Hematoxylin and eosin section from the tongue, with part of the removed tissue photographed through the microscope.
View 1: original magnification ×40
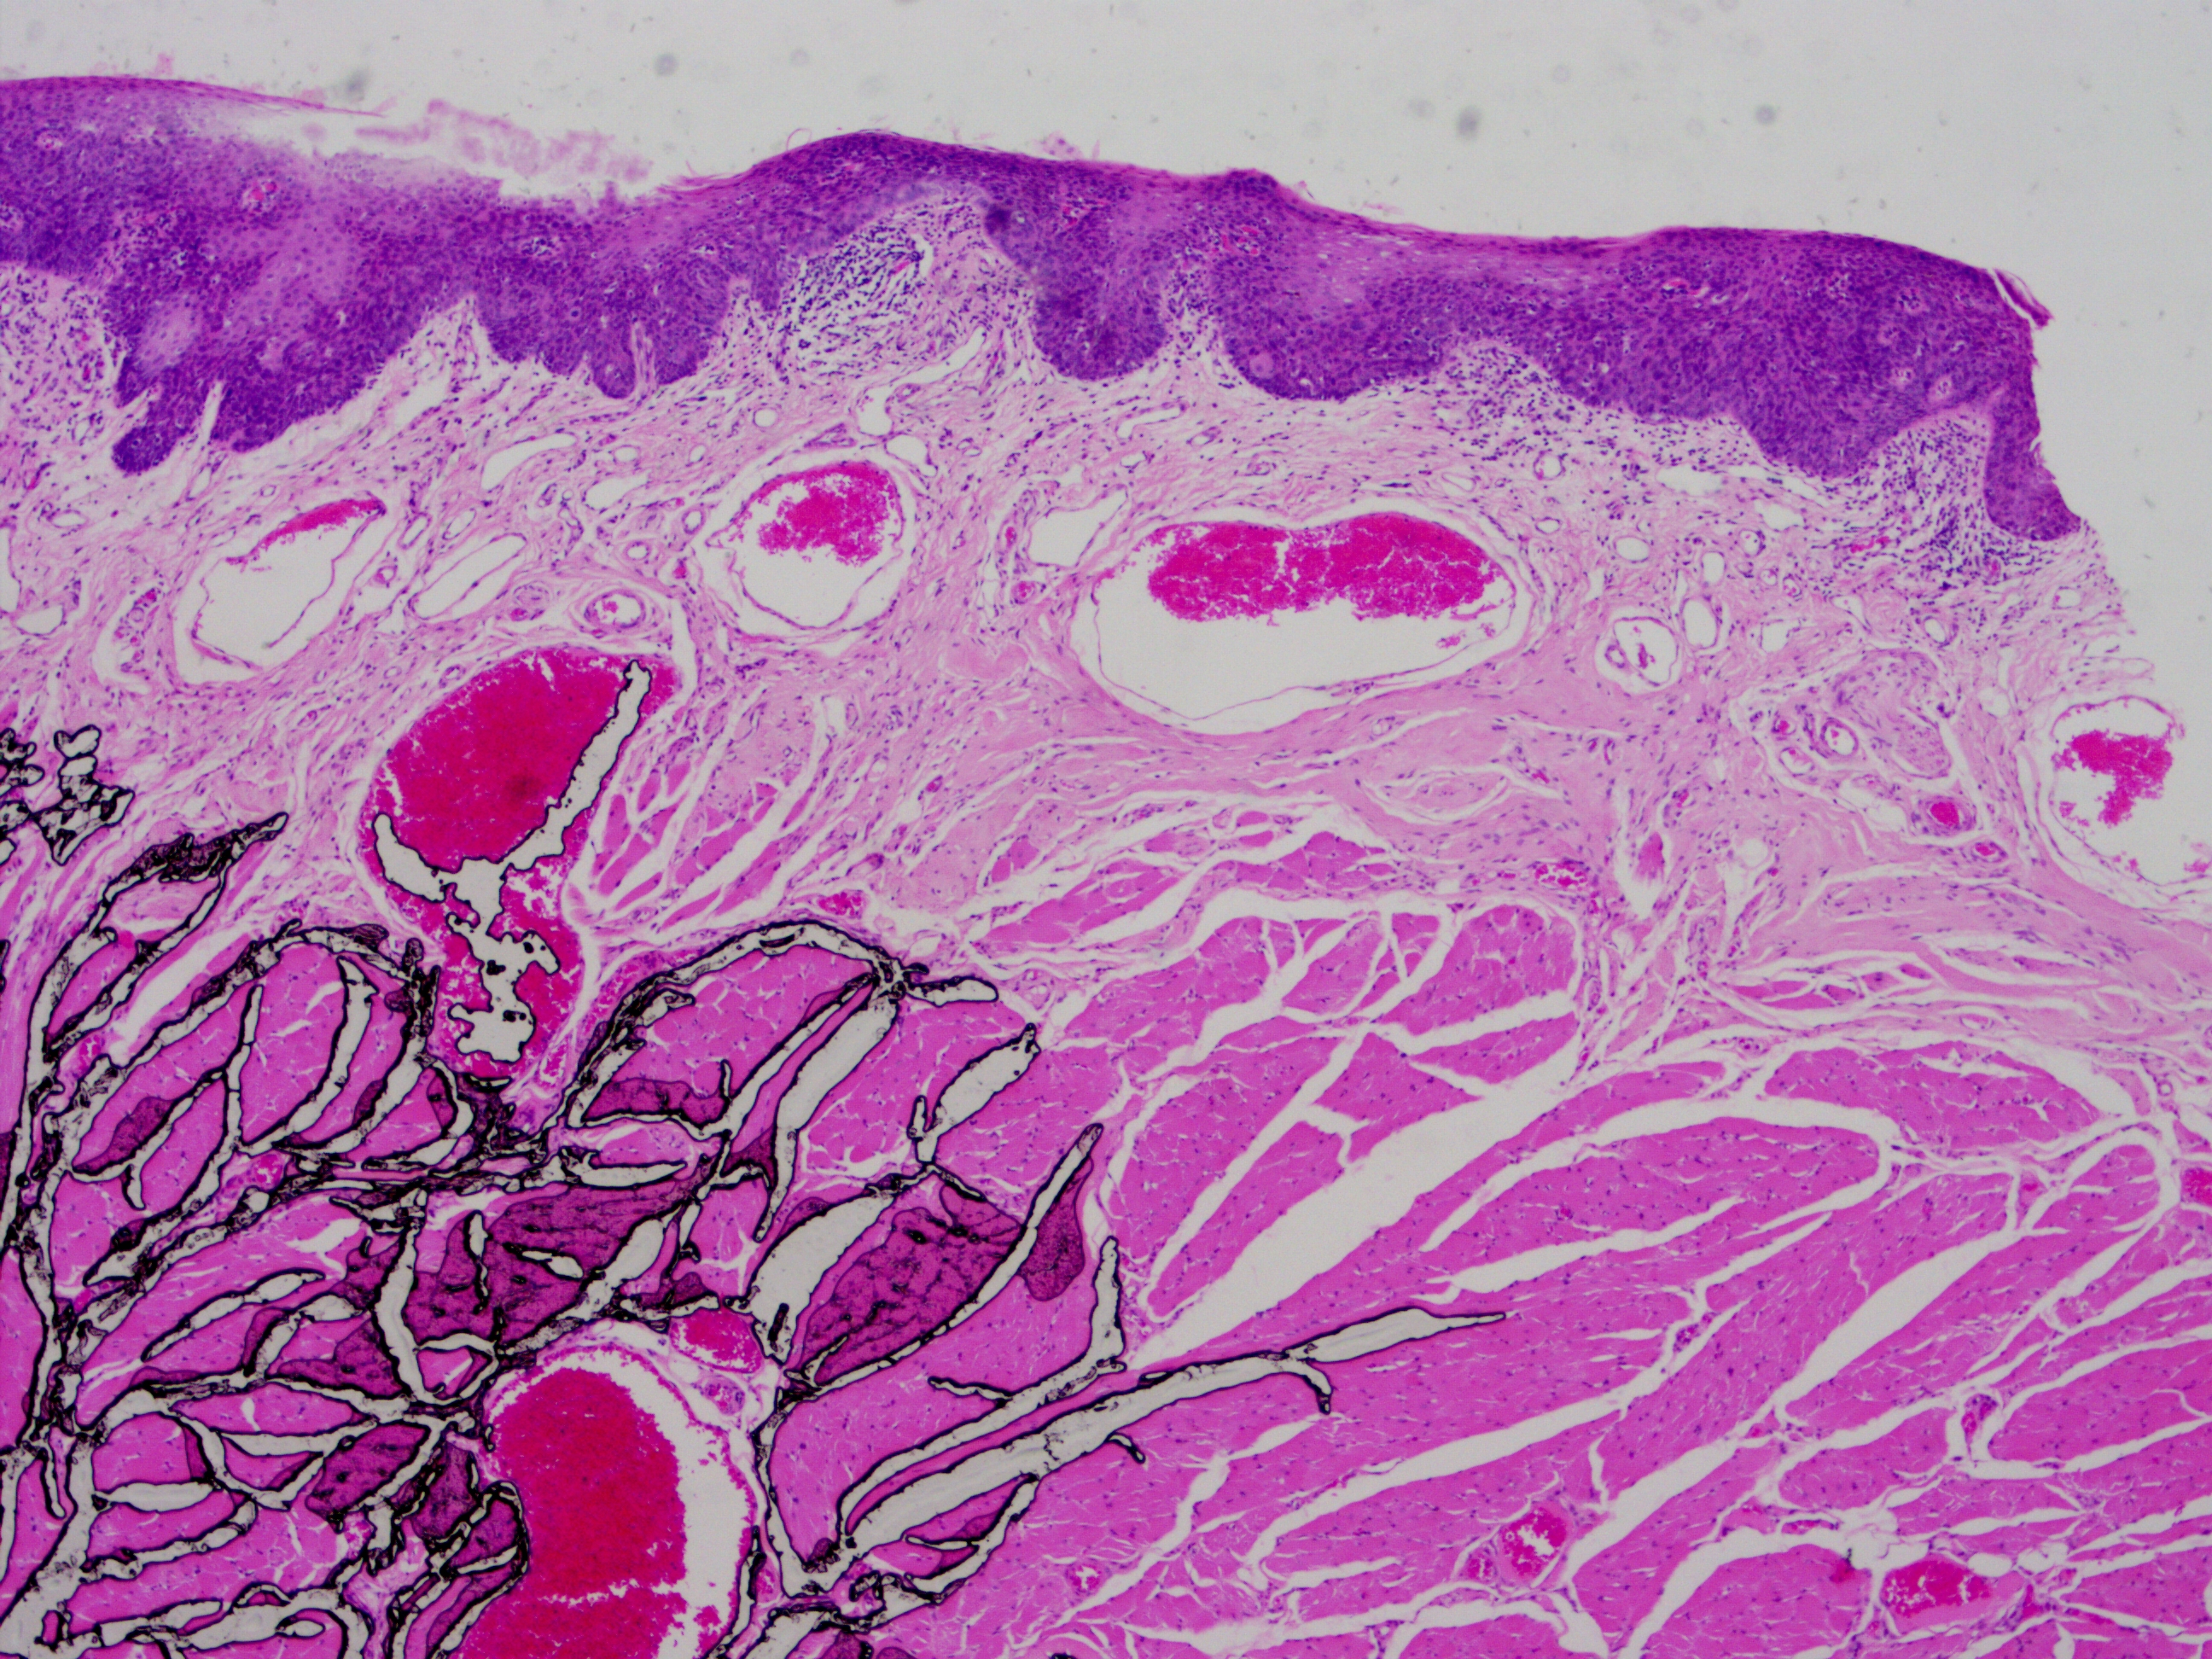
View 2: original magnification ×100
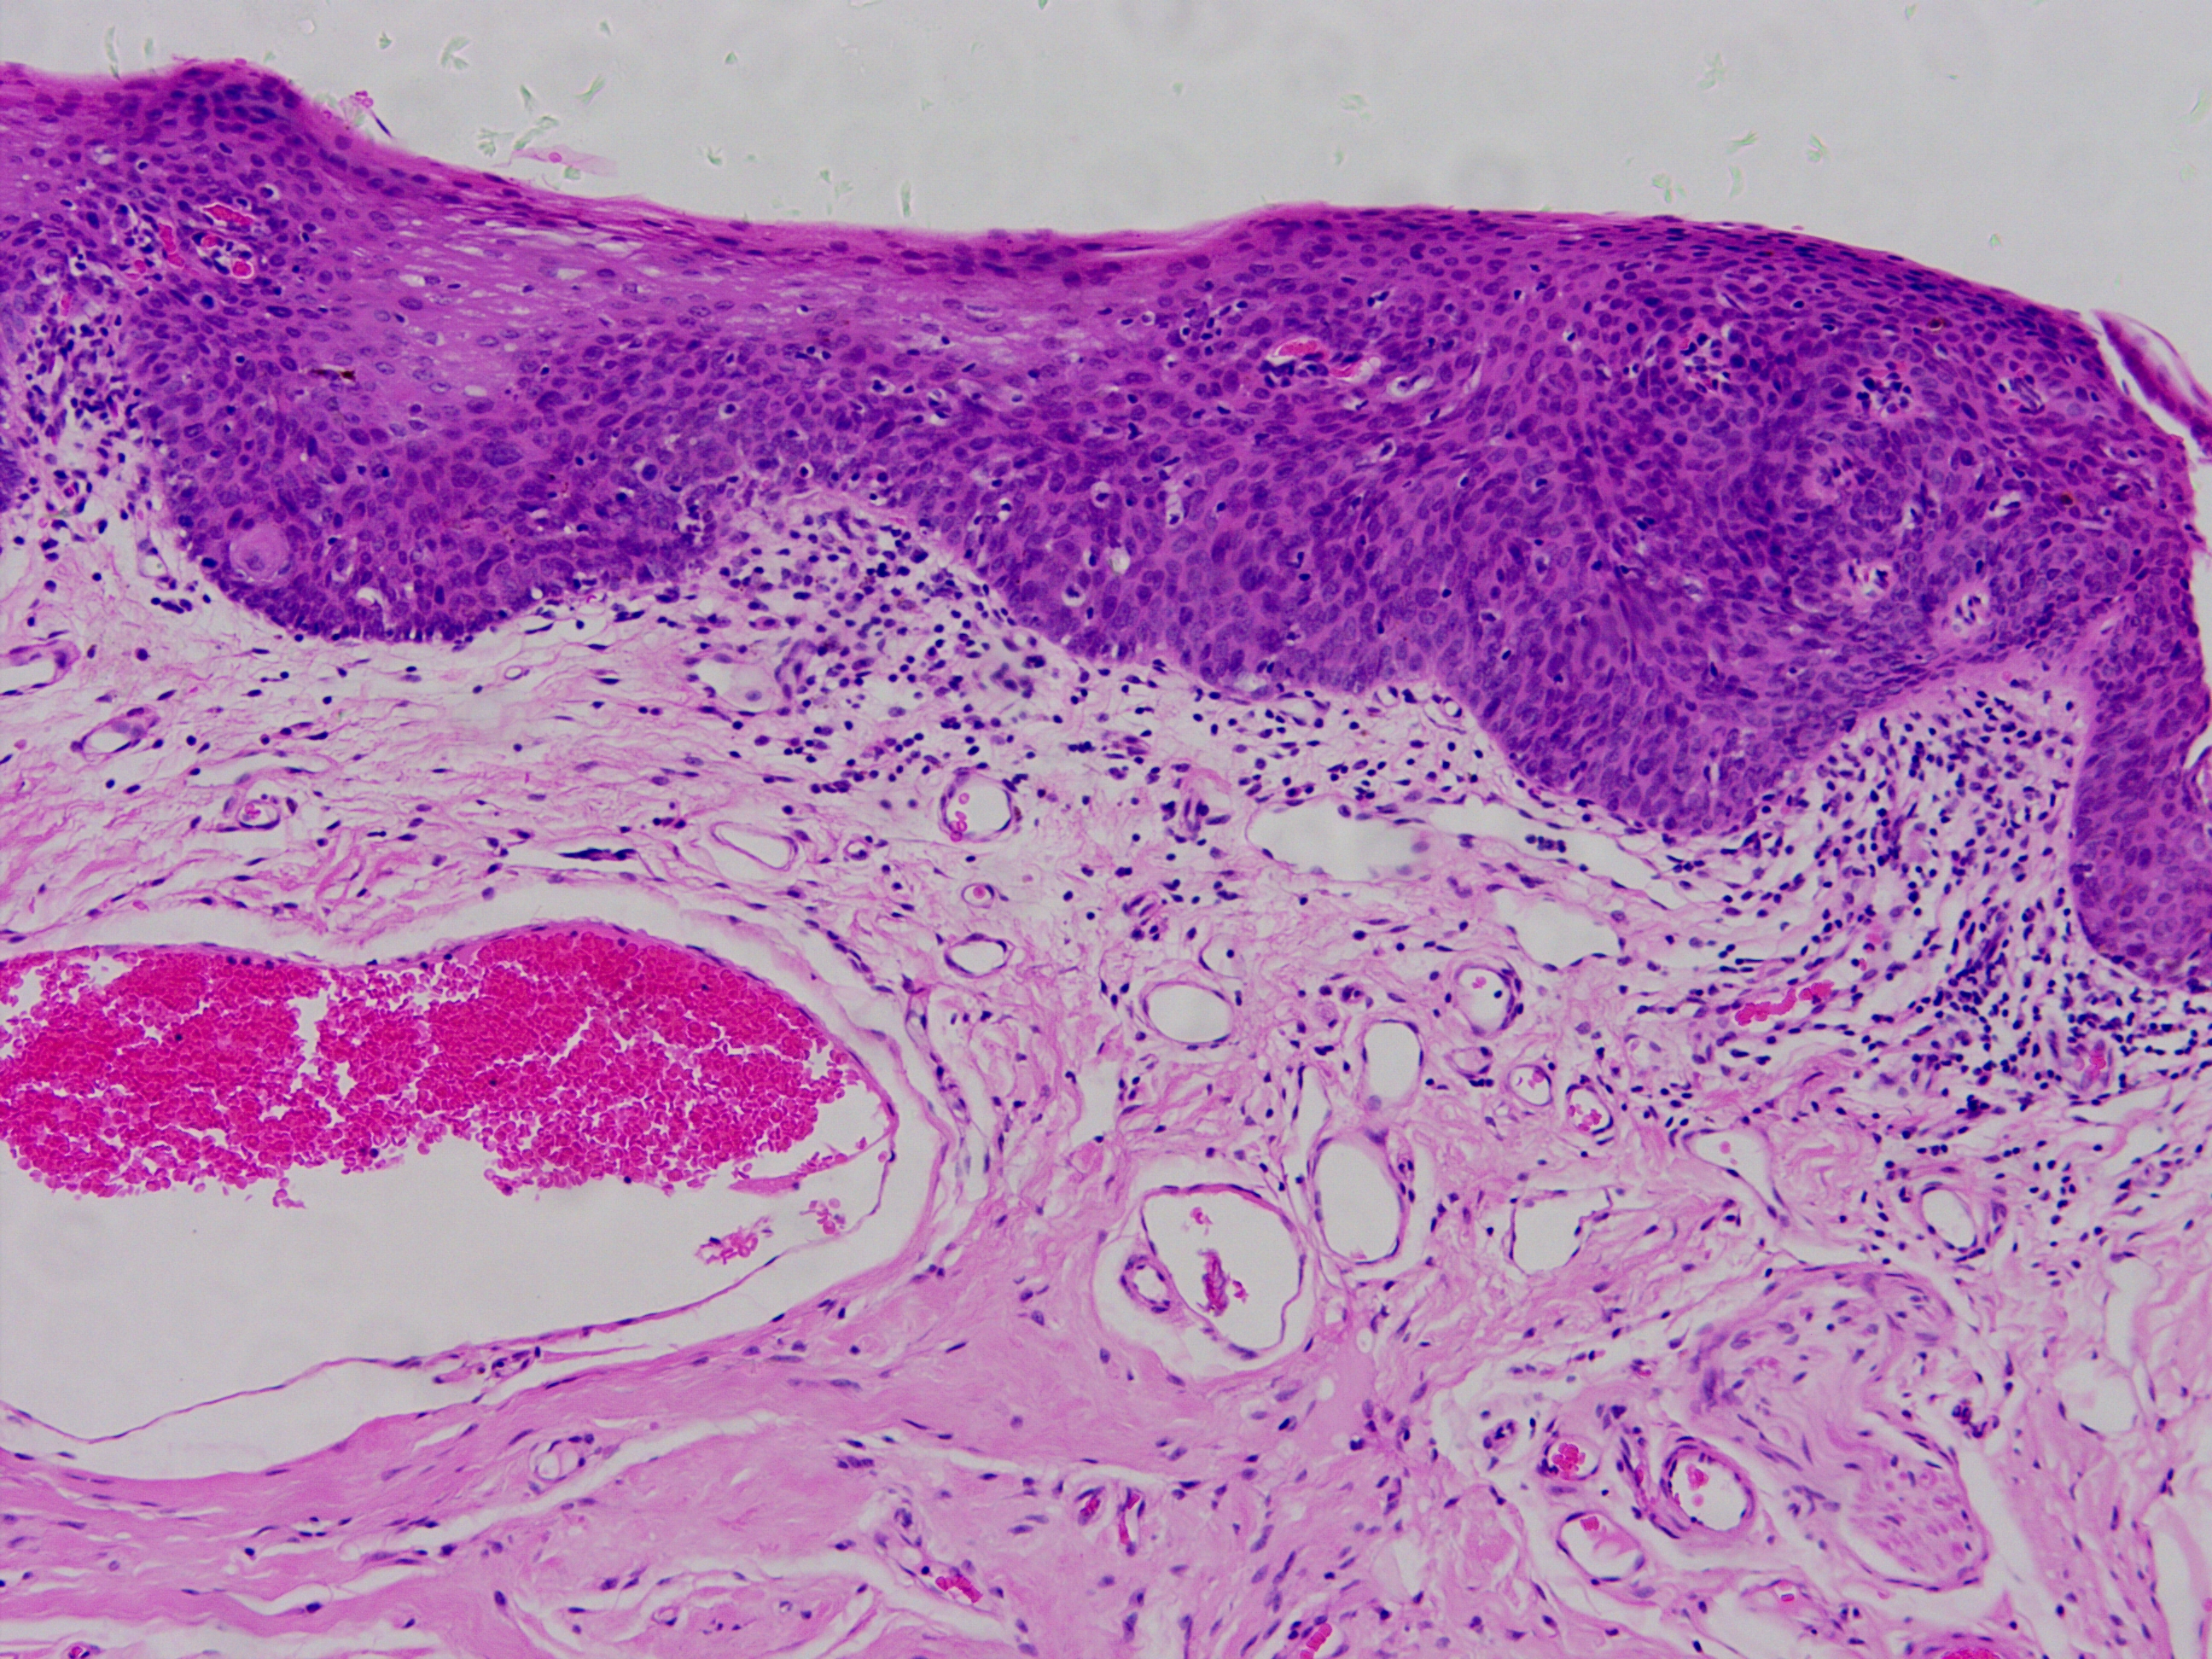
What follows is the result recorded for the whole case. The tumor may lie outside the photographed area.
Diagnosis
Squamous cell carcinoma (SCC).
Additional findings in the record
No evidence of perineural invasion, vascular invasion or metastasis to head and neck lymph nodes is recorded. The record gives the surgical margin as clear of tumor.